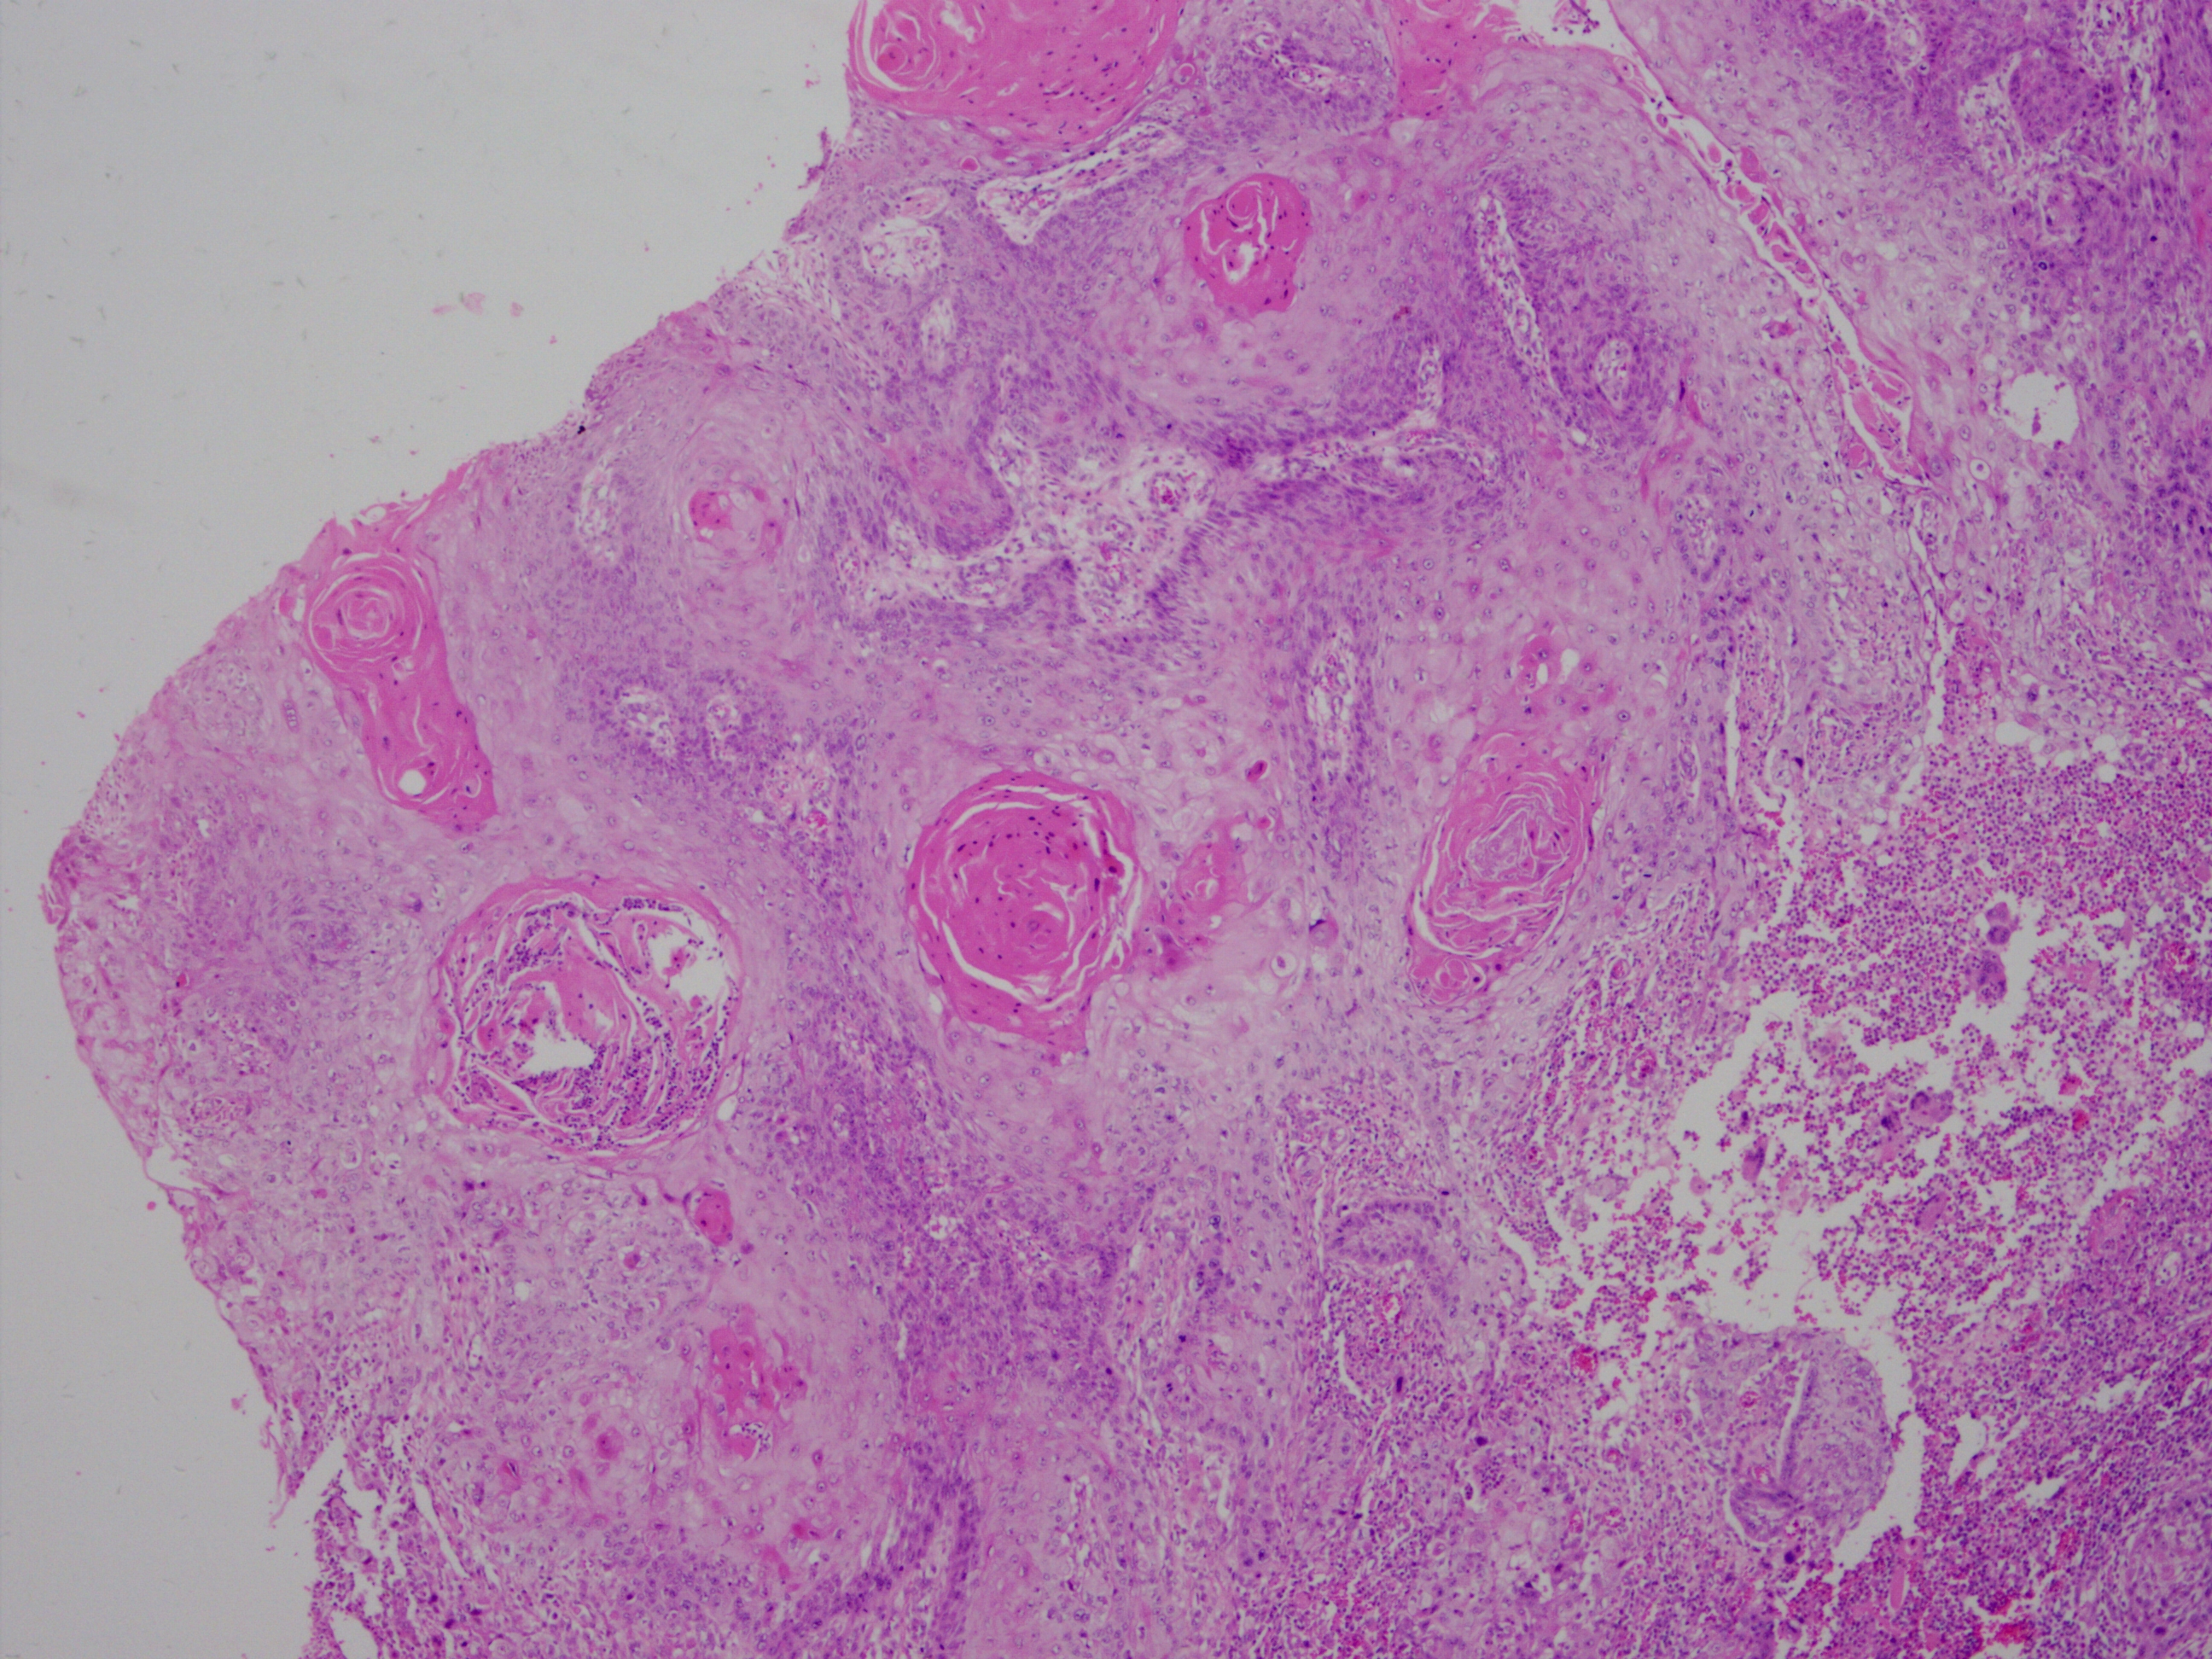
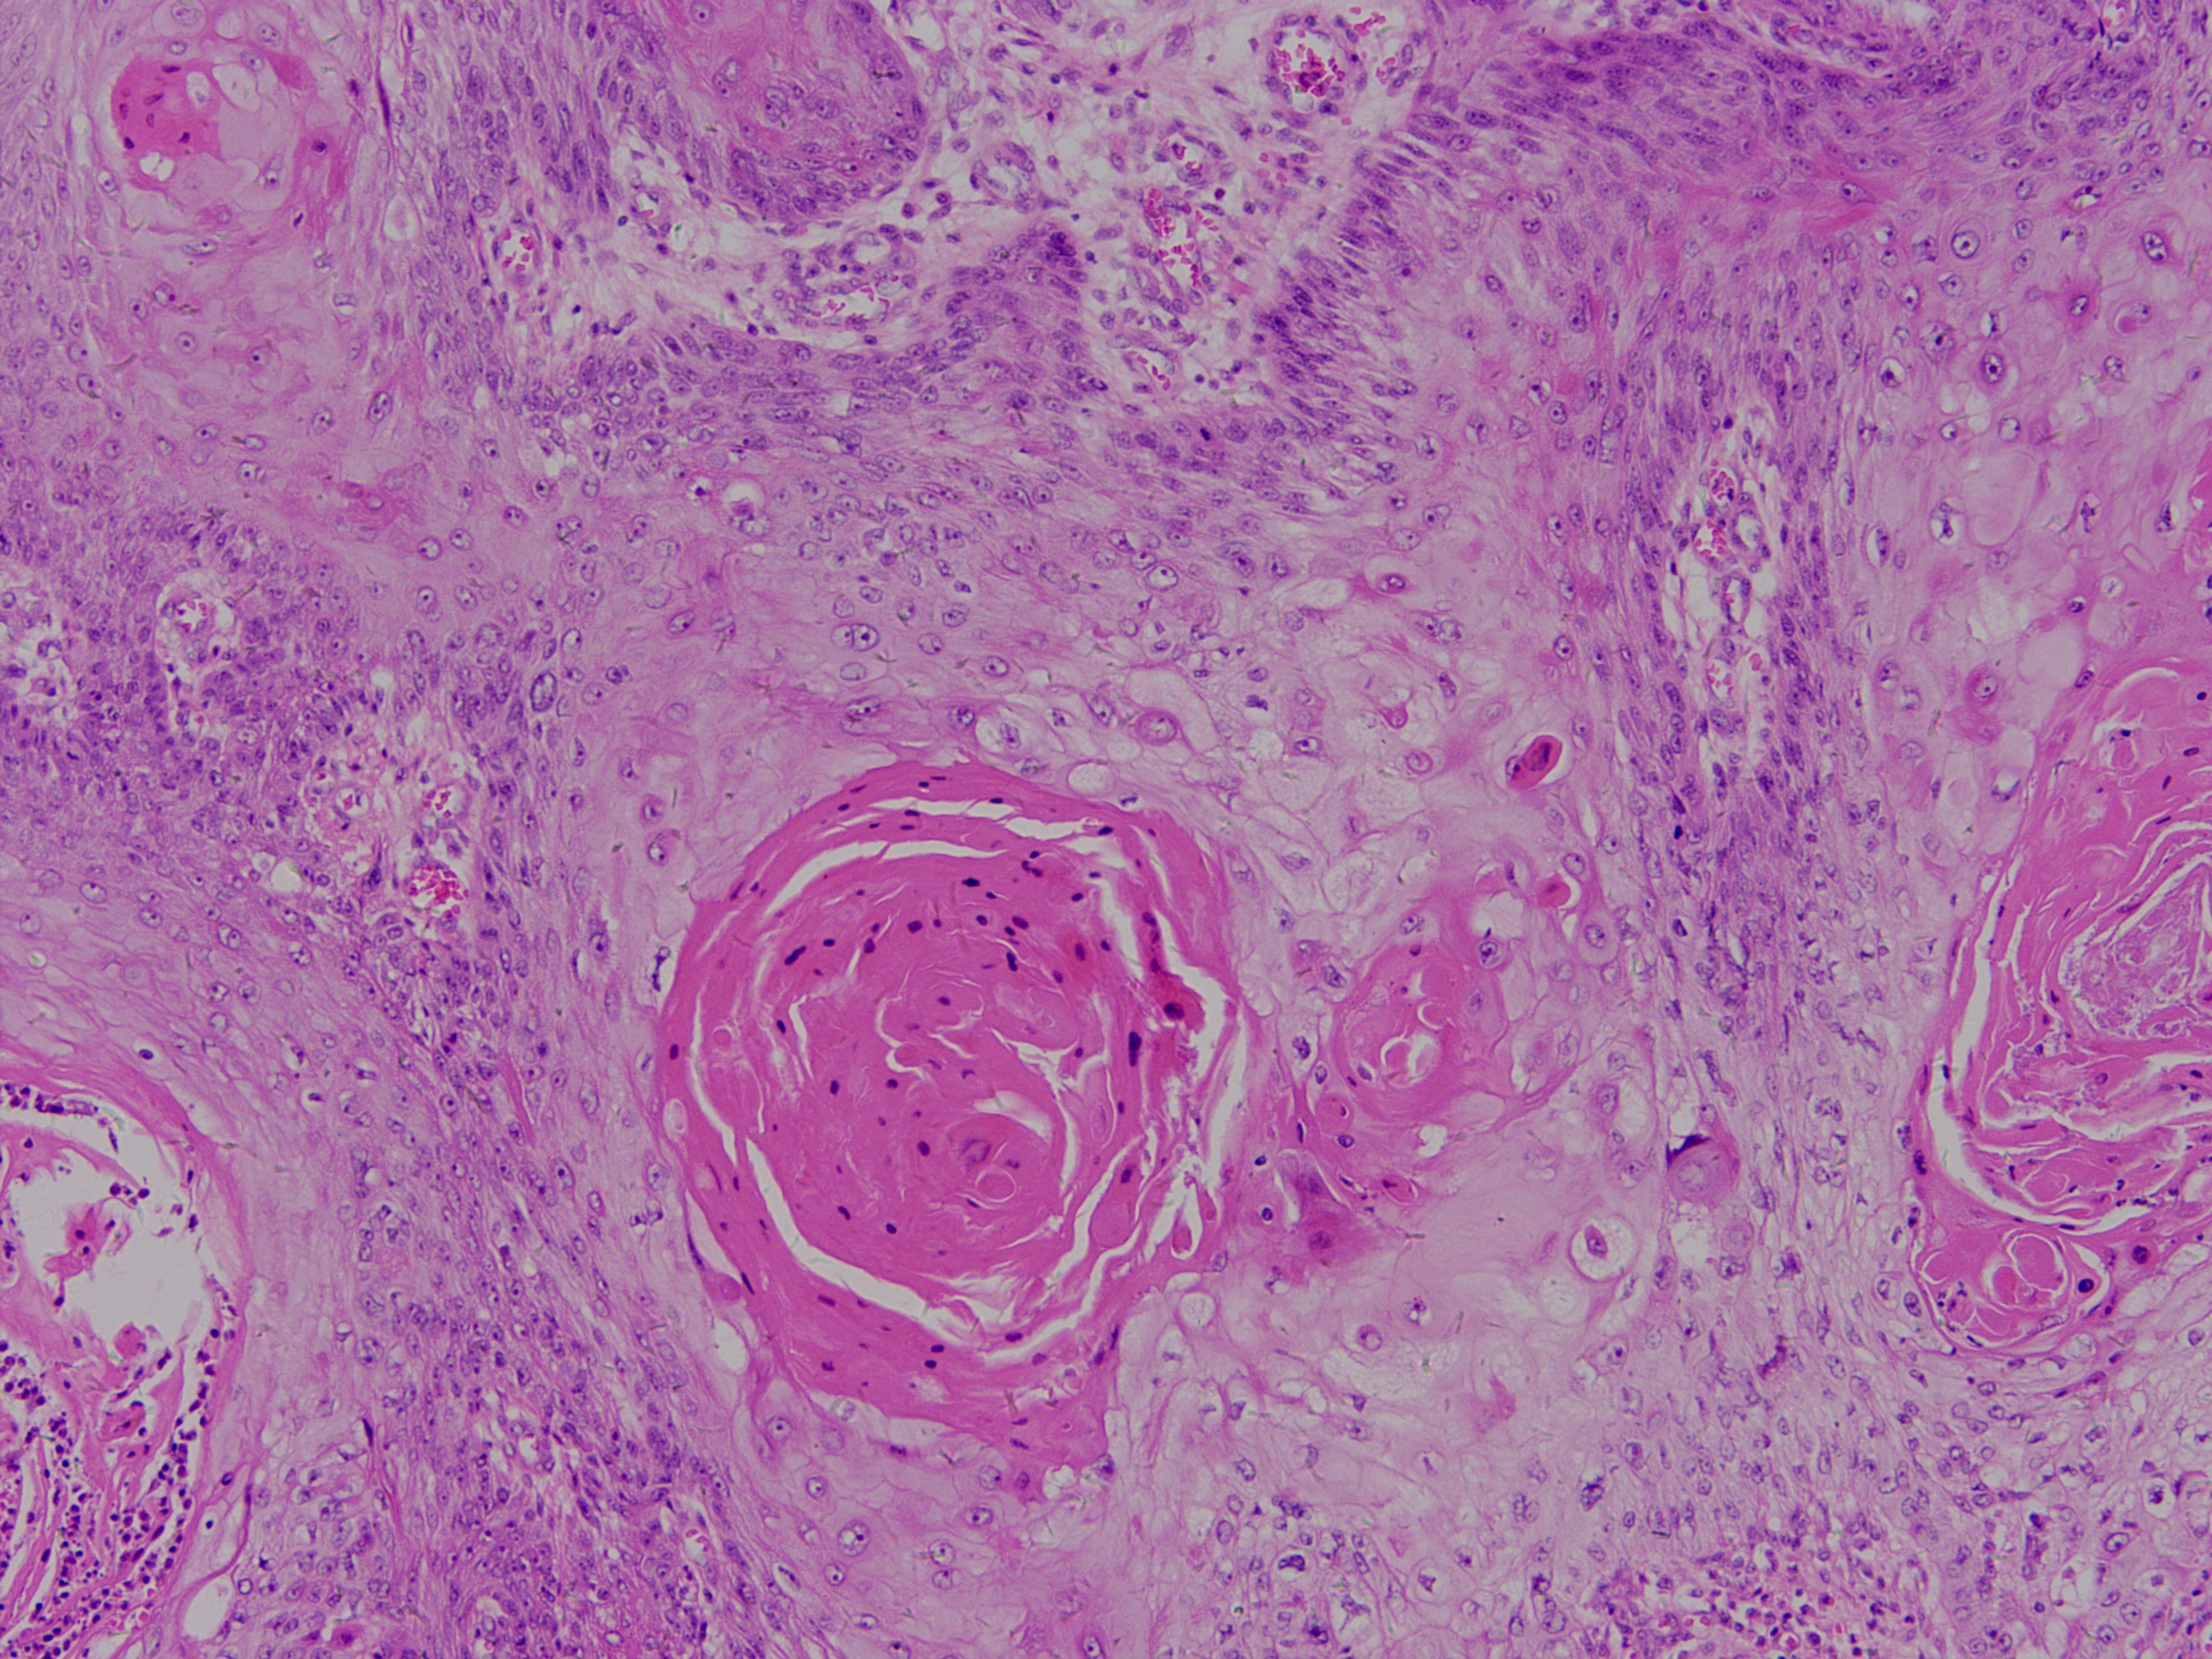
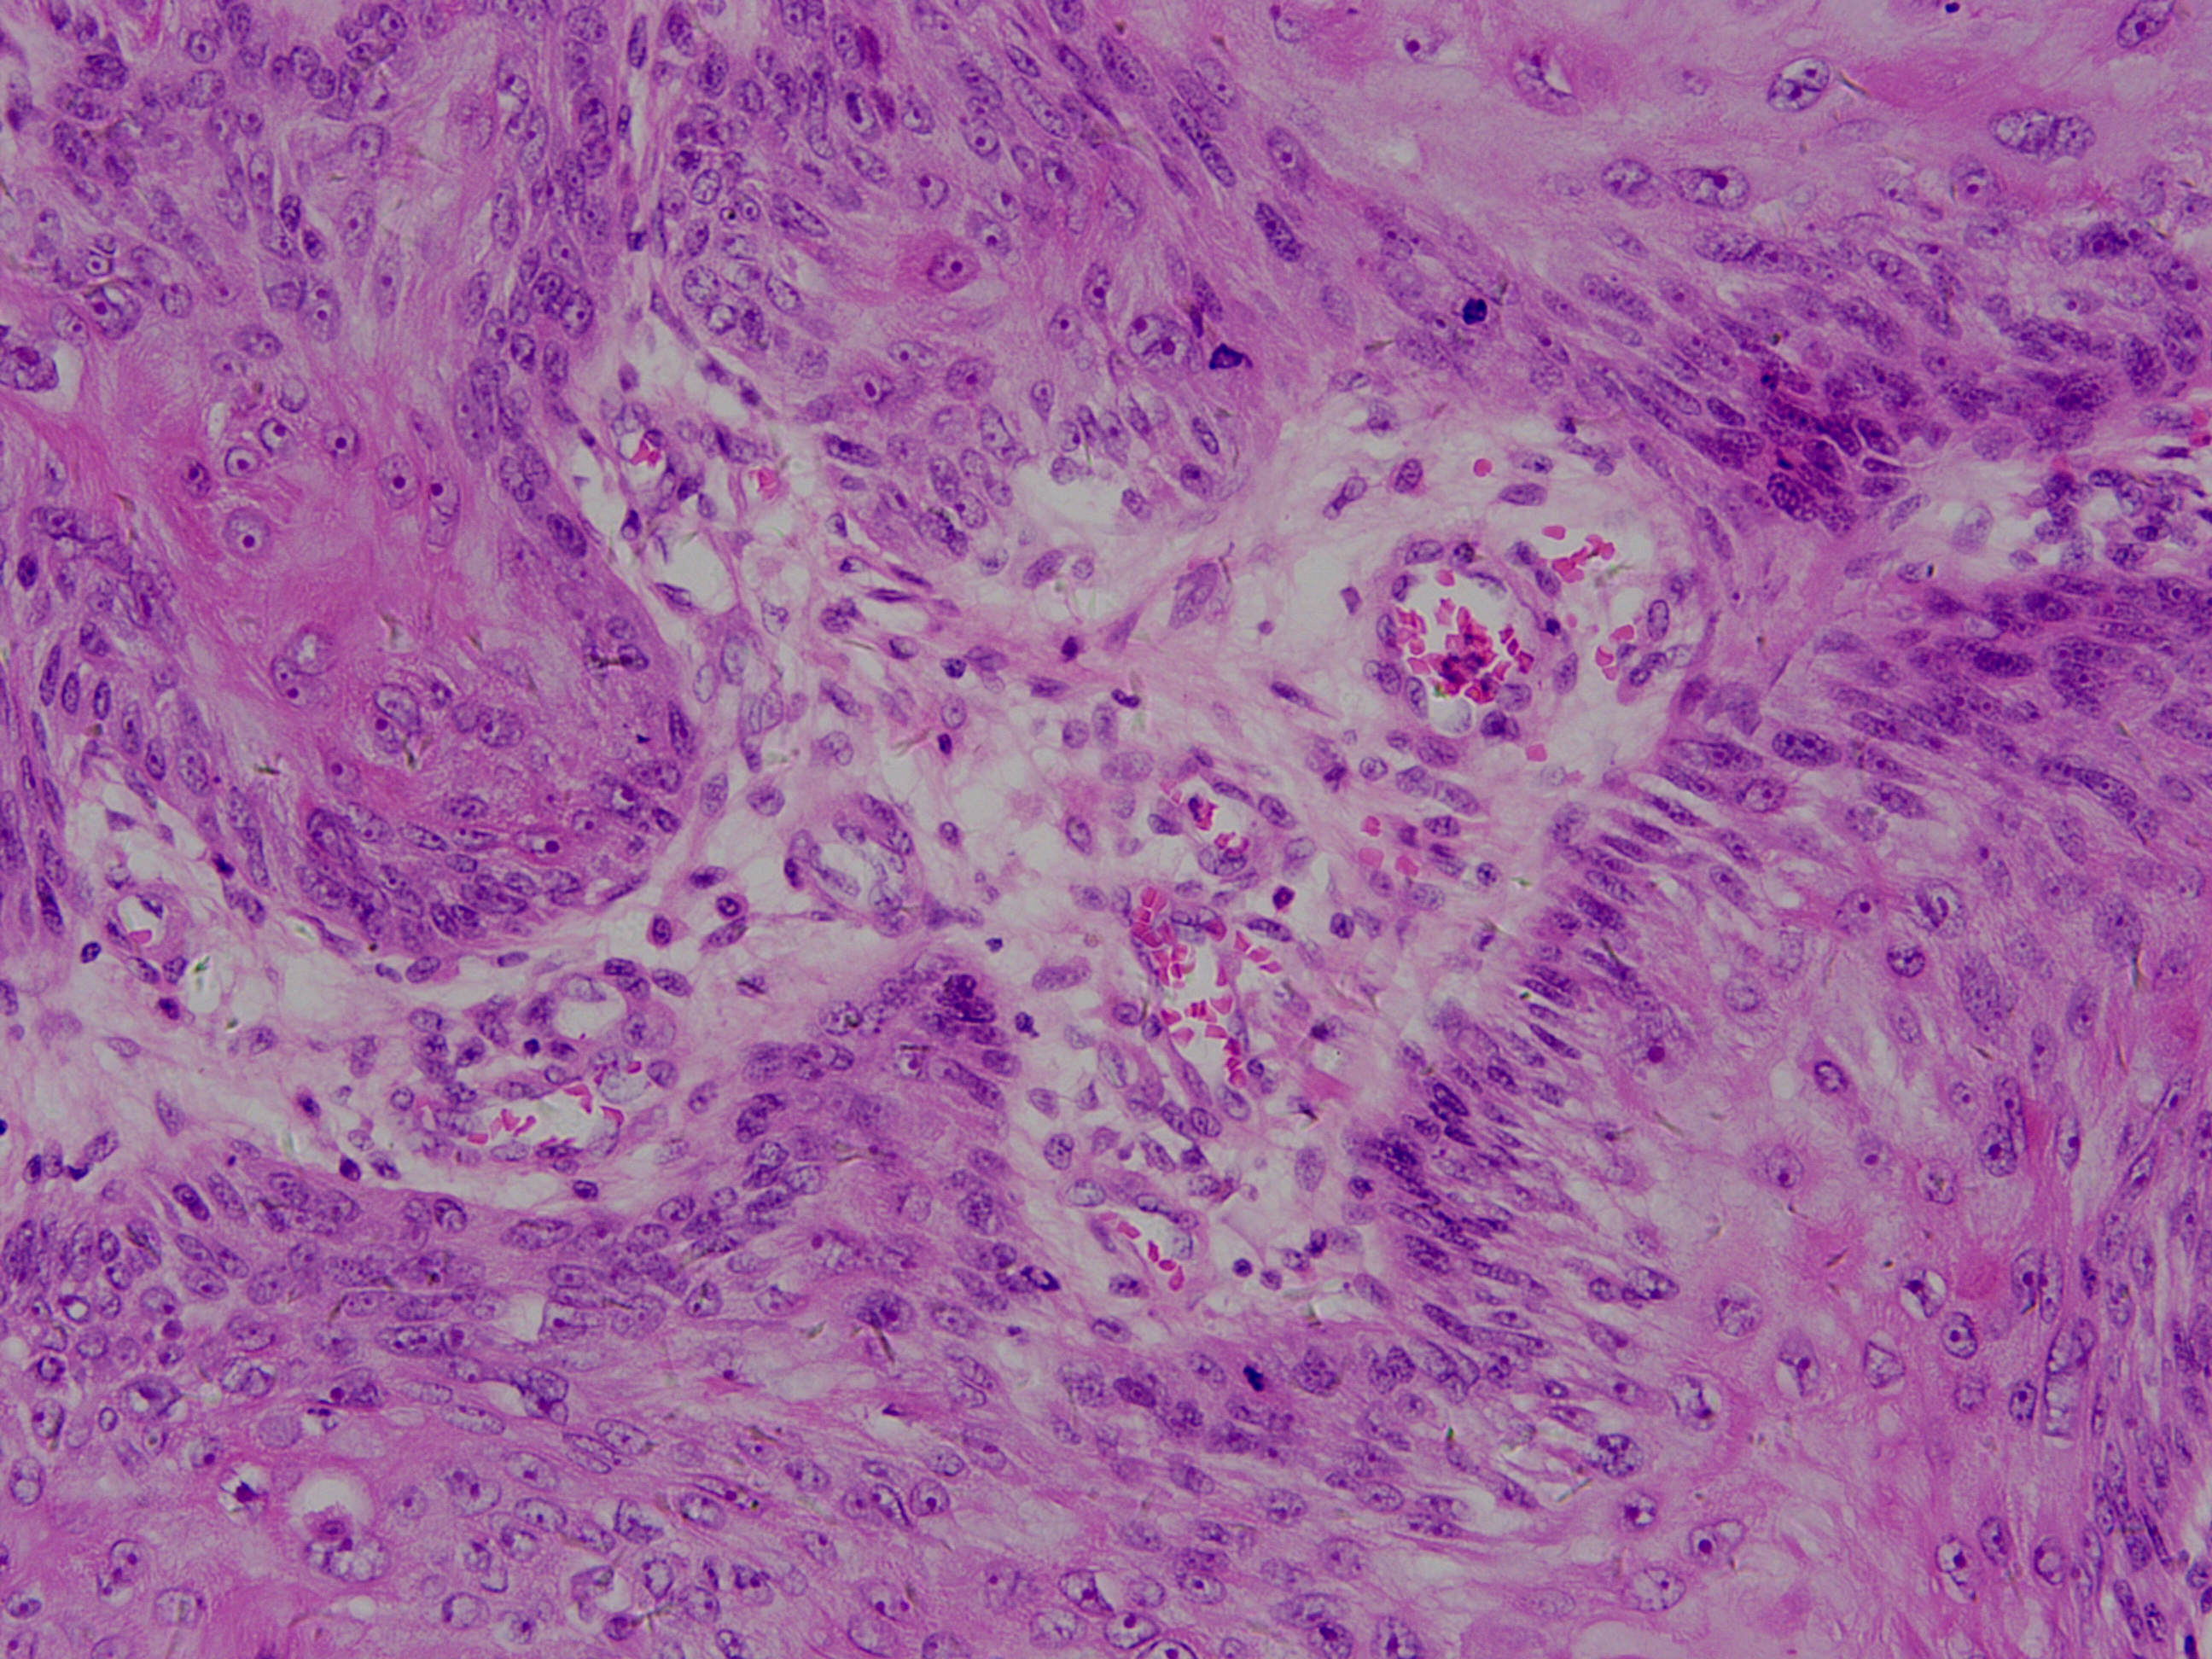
H&E section from the tongue showing the tumor core at total magnifications of 40×, 100× and 200×, in that order.
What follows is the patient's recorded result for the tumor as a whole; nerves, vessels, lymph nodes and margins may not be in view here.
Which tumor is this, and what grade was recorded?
Squamous cell carcinoma, well differentiated.
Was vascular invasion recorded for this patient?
No, none was recorded.
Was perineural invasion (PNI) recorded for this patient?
No, none was recorded.
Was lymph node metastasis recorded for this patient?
No.
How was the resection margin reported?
Clear of tumor.